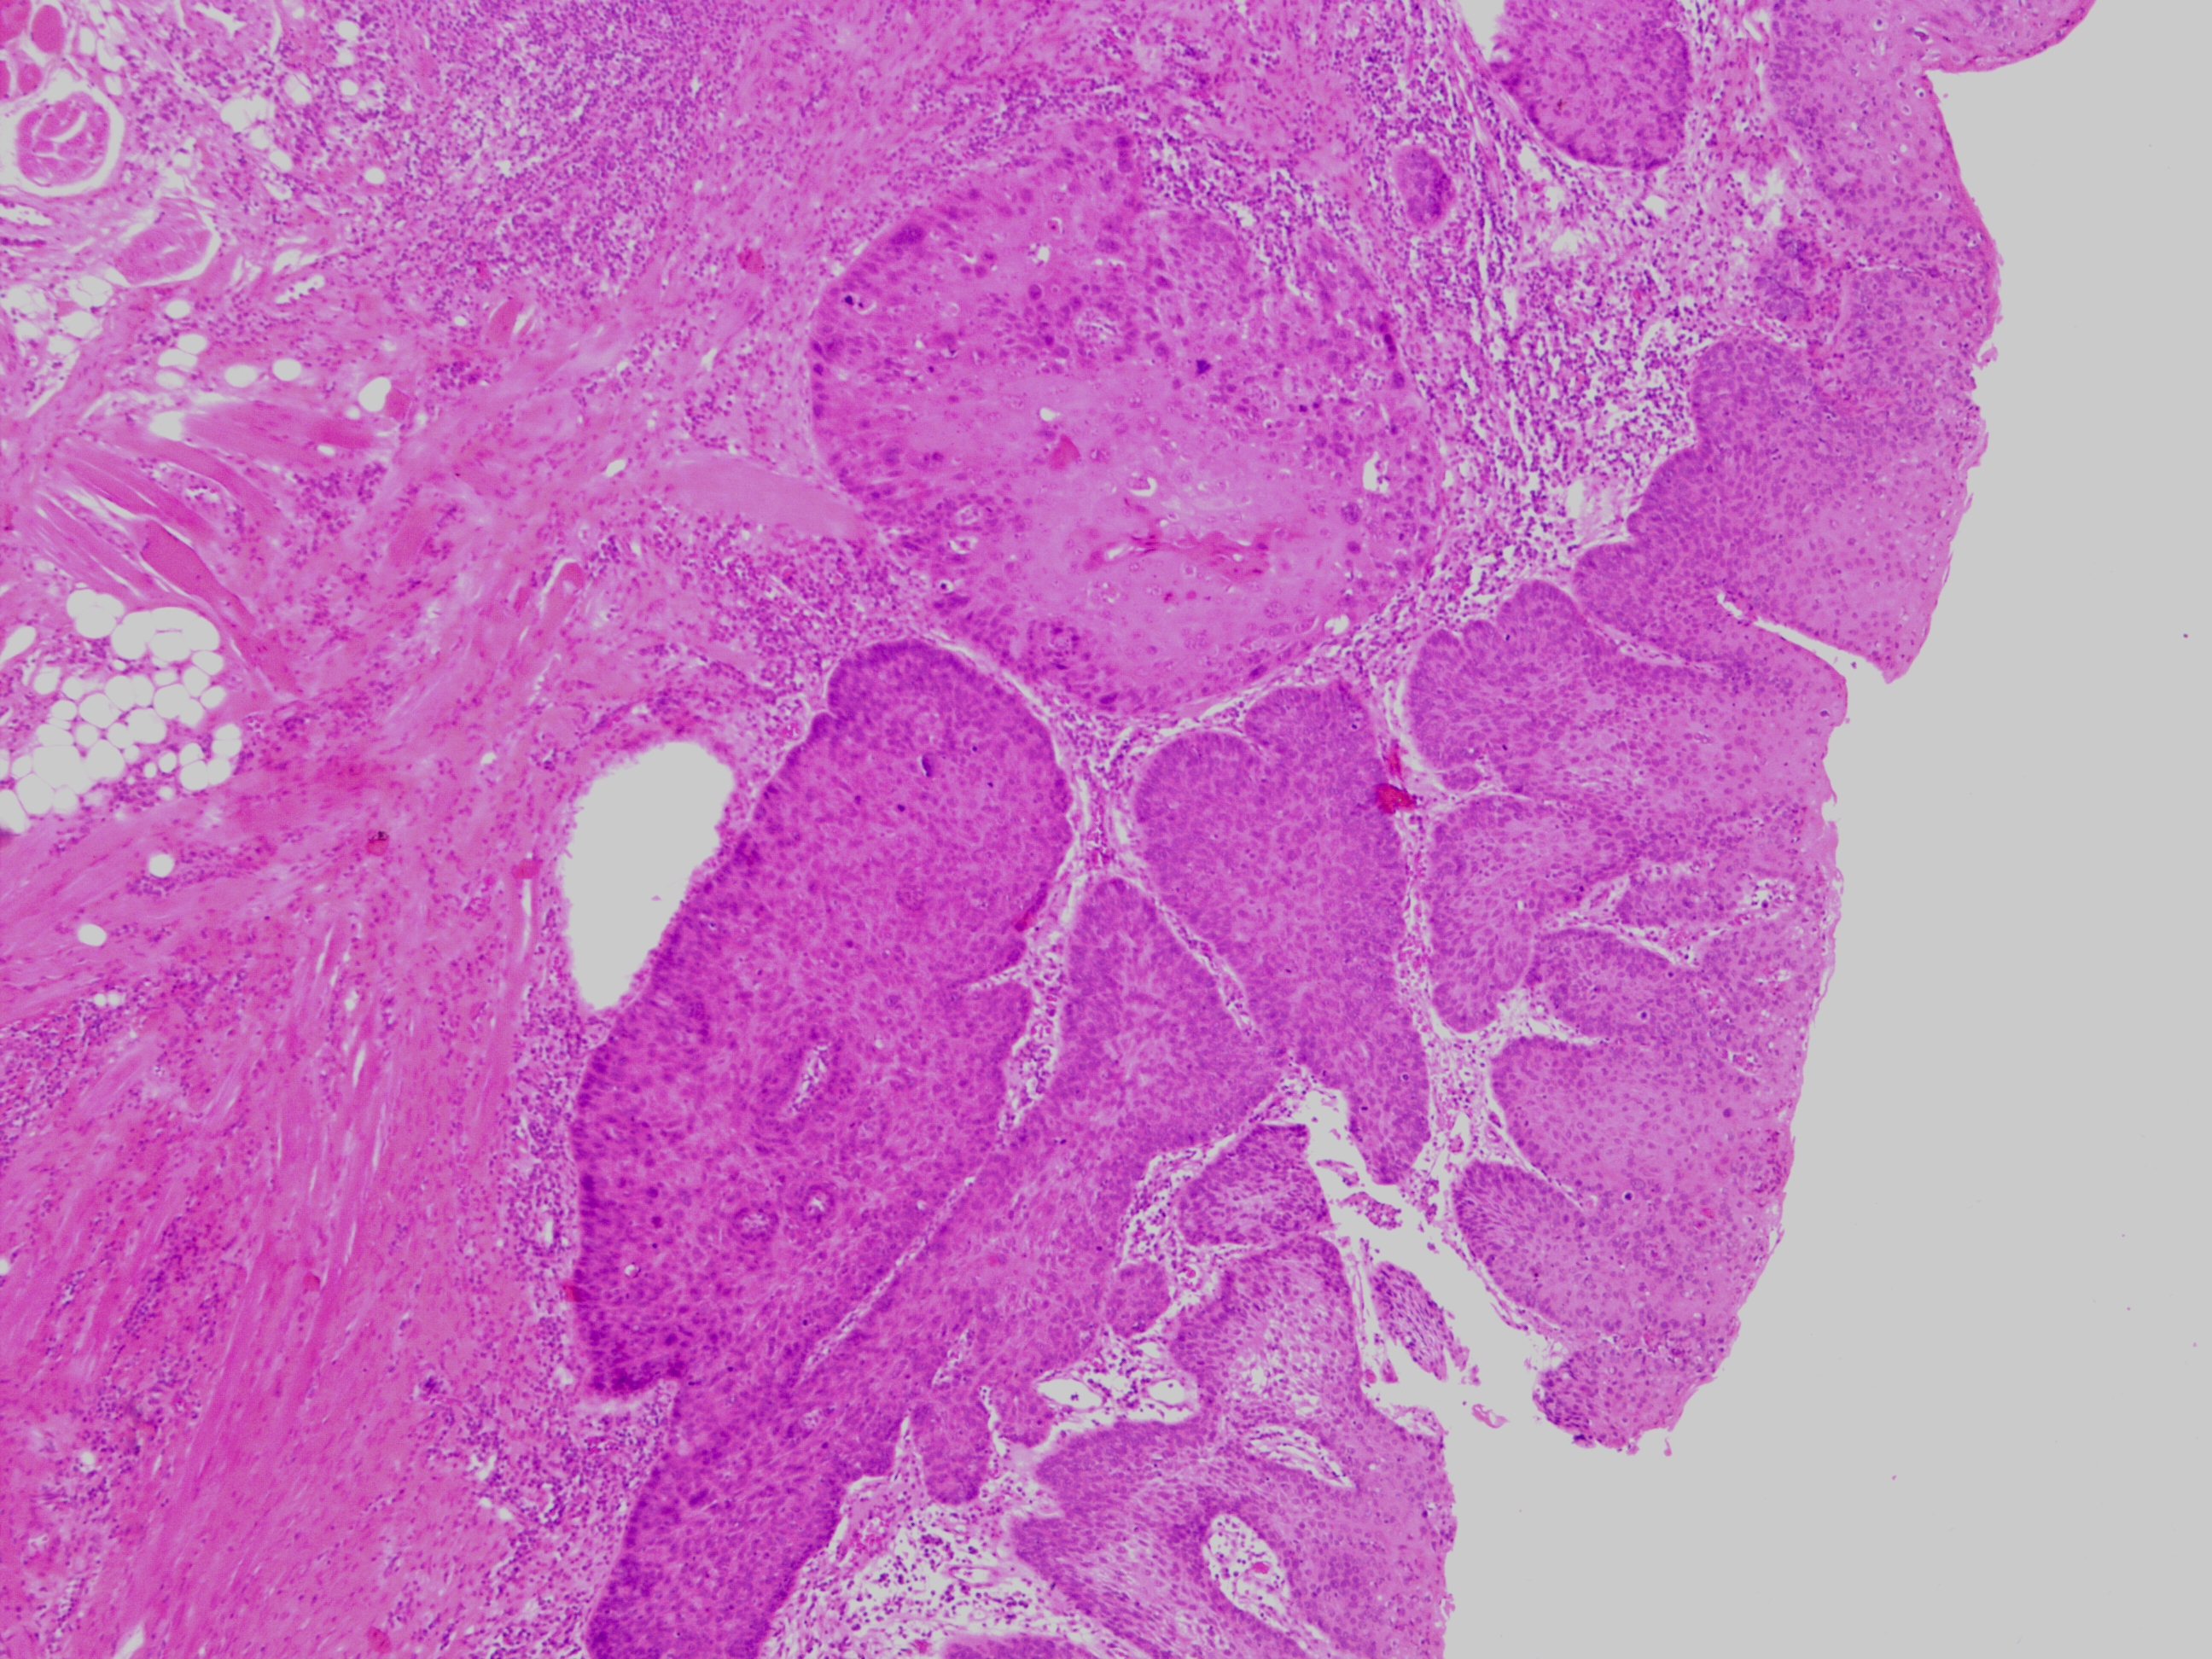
Figure 1. H&E, total magnification 40×.
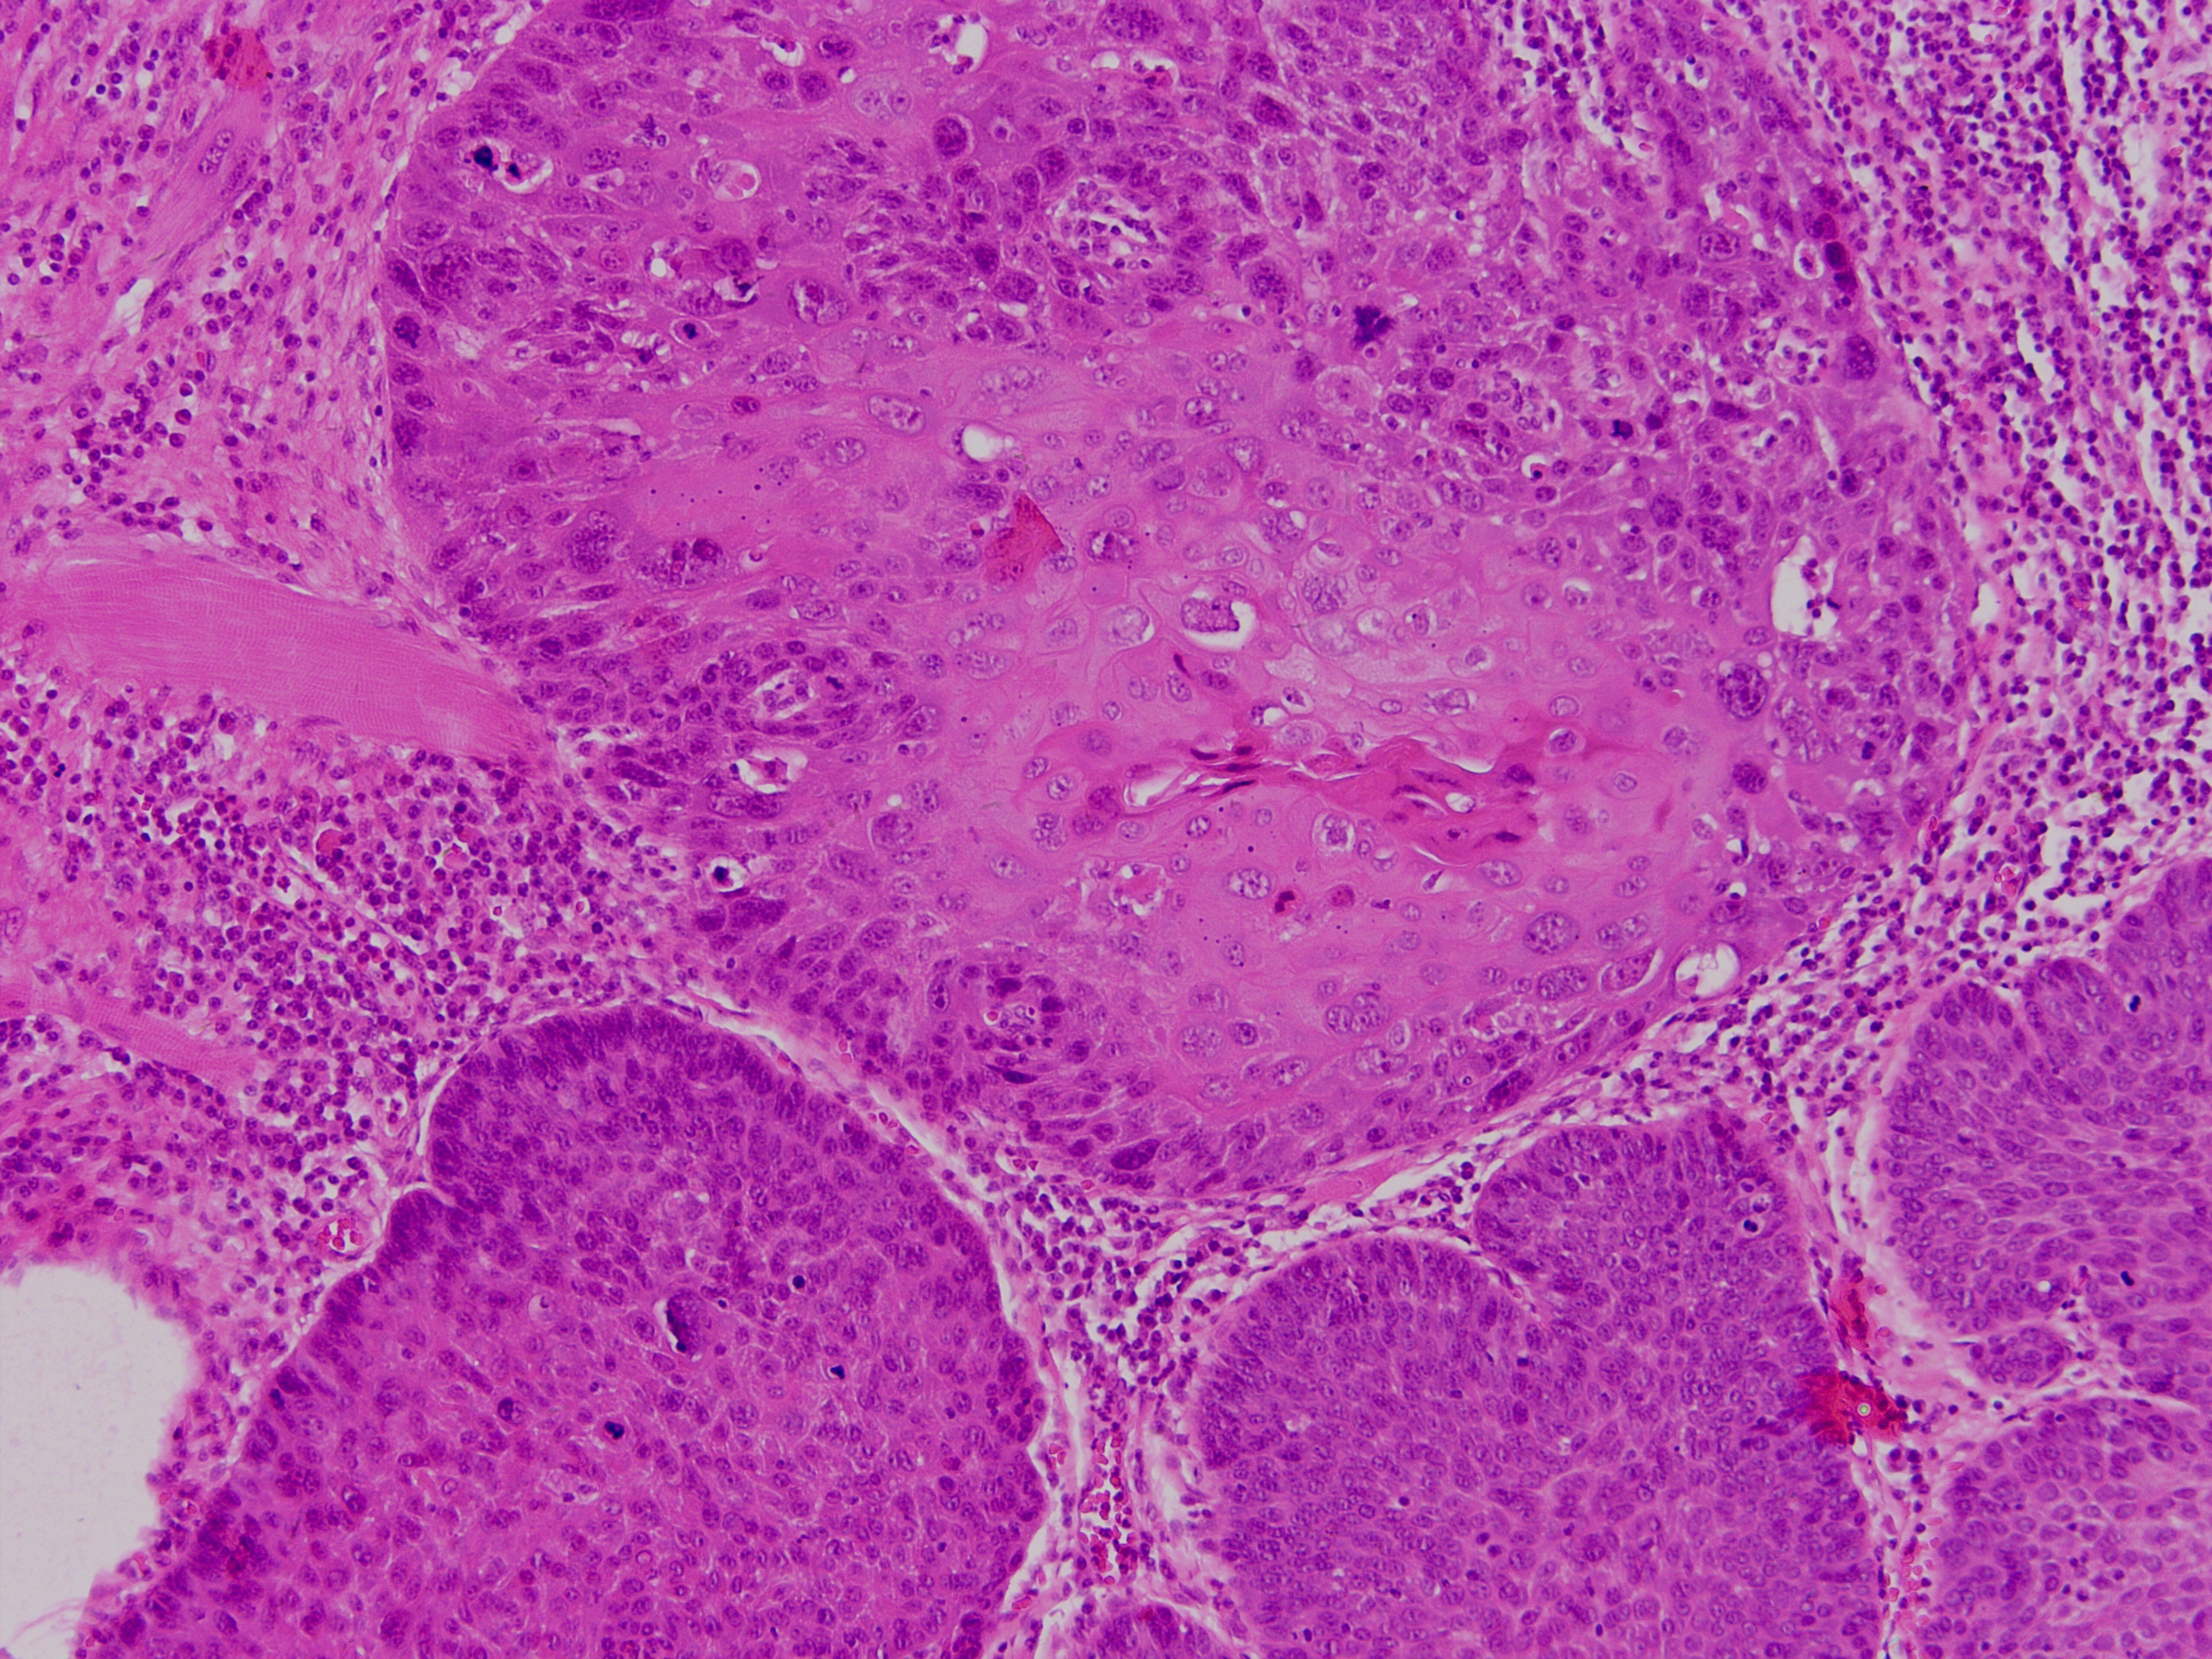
Figure 2. H&E, total magnification 100×.
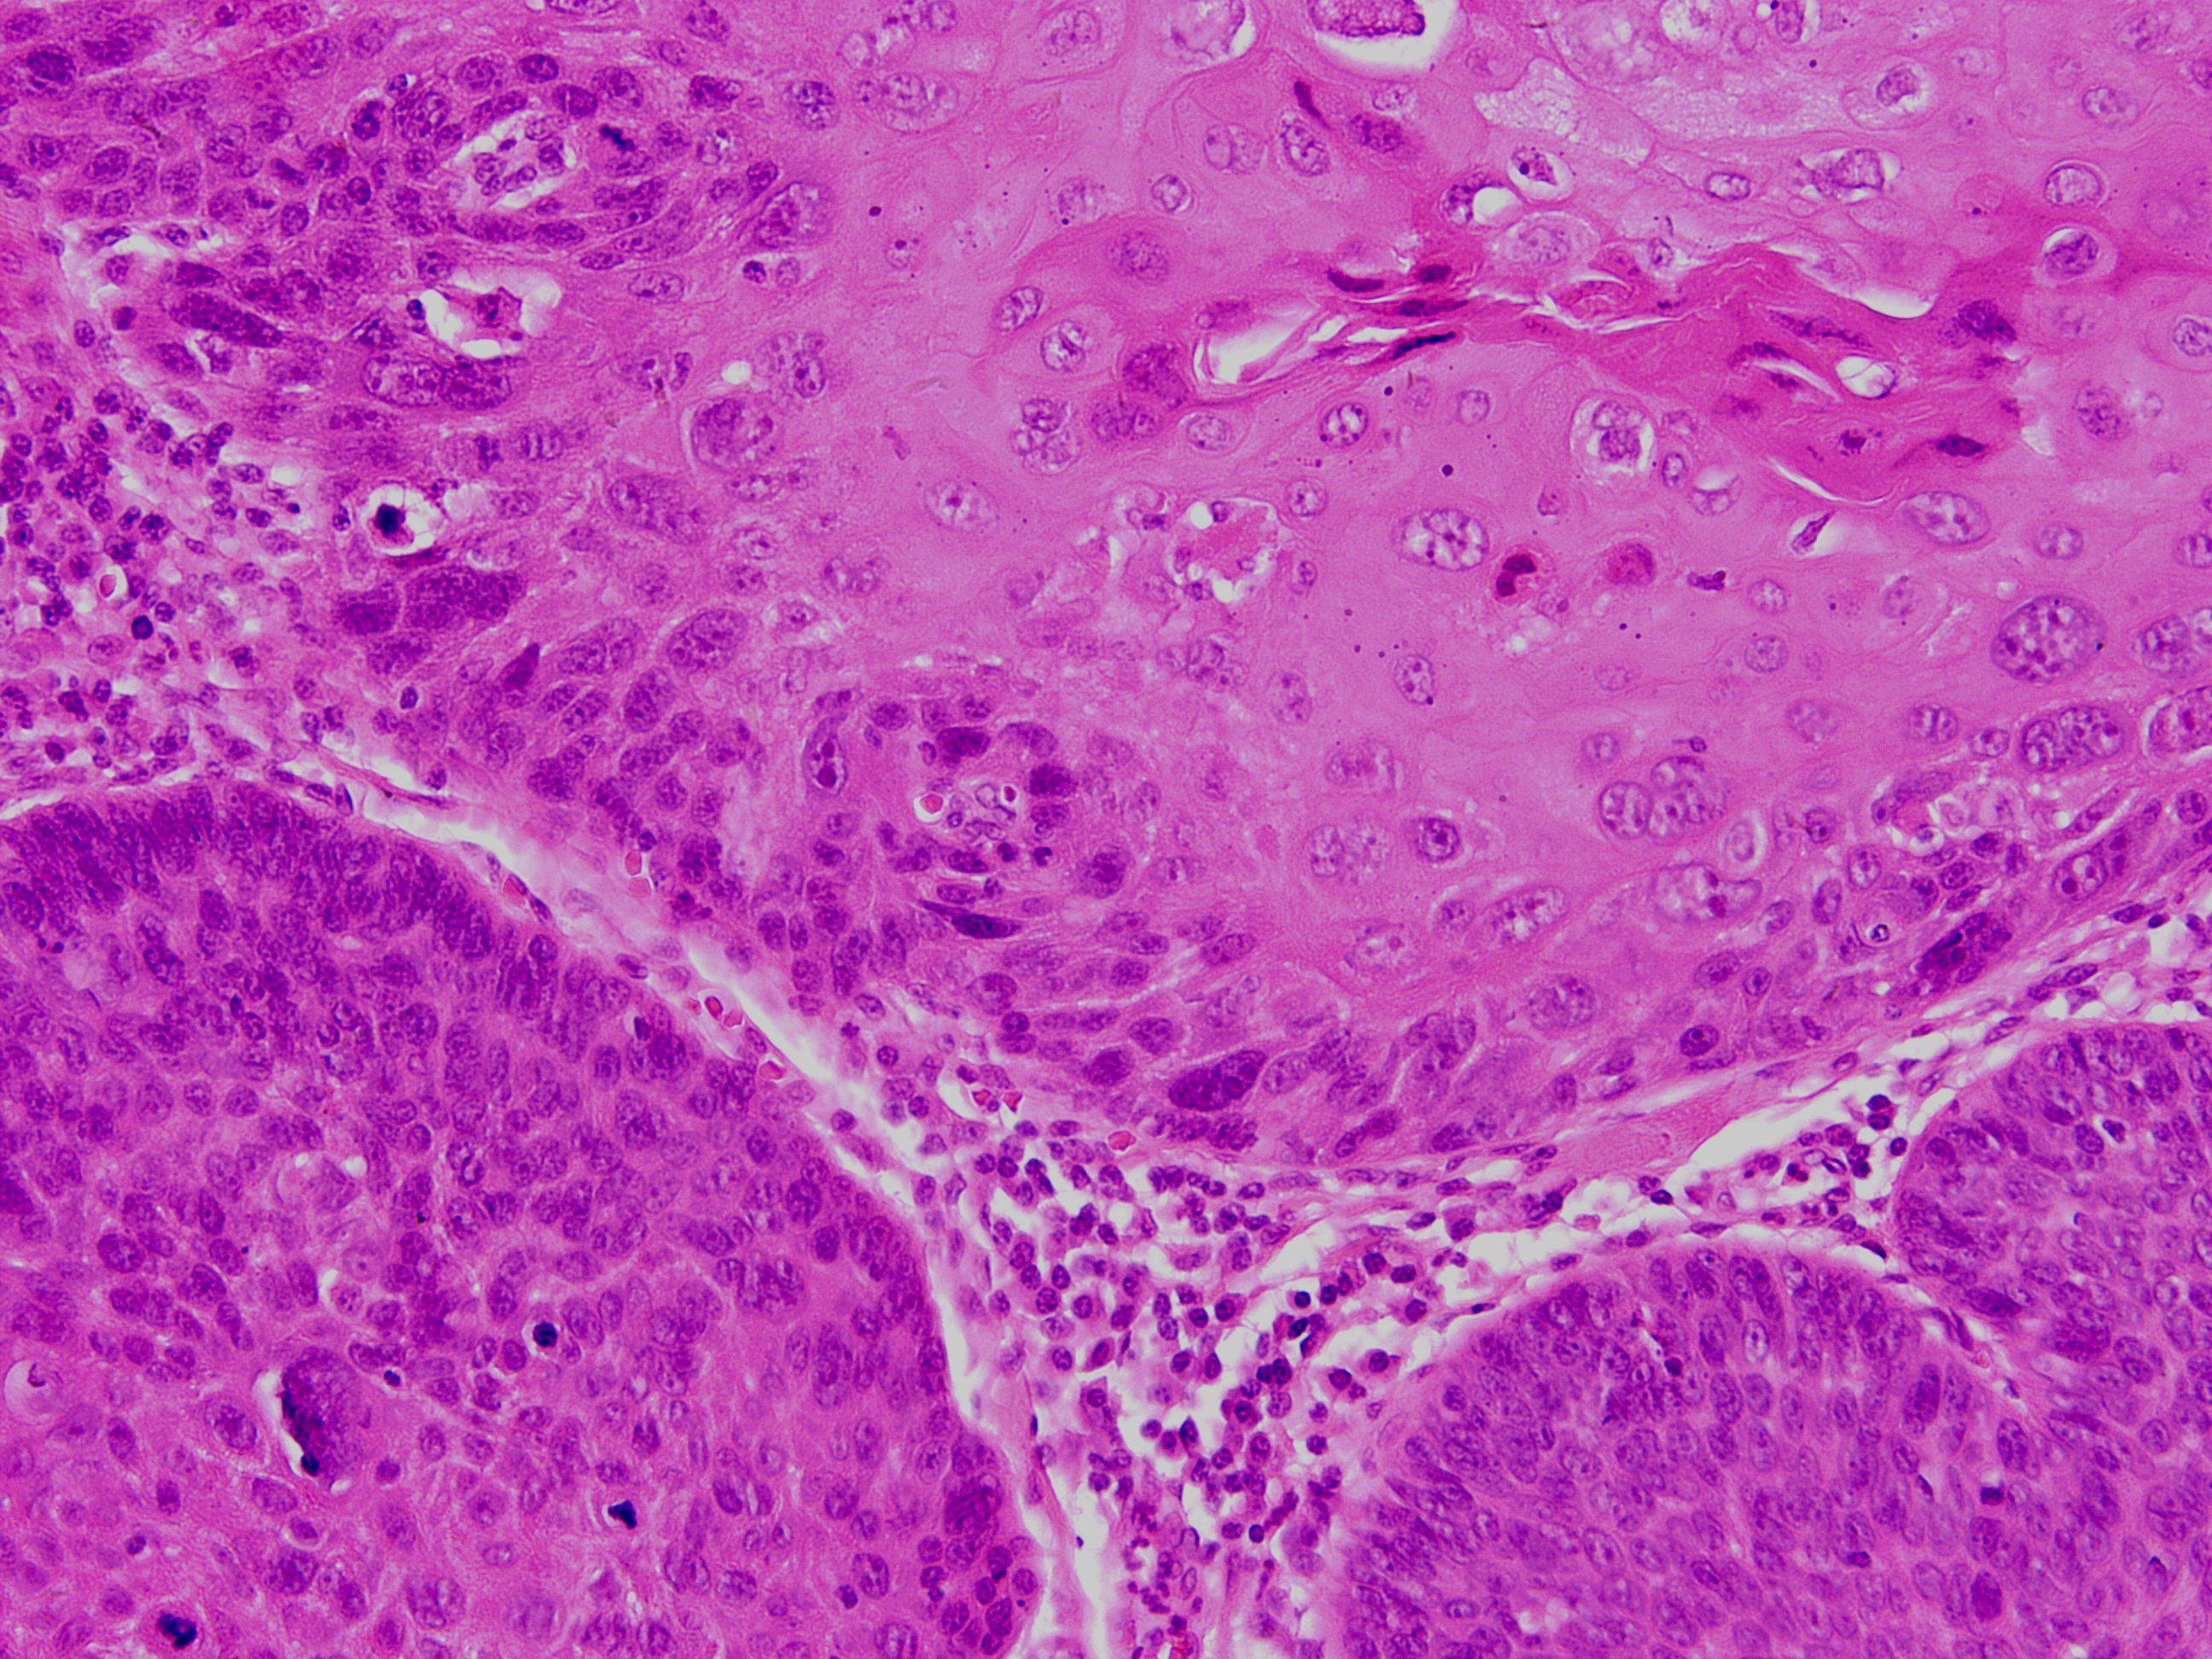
Figure 3. H&E, total magnification 200×.
Three microscope photos: a lesion removed from the tongue, stained with H&E, showing the central part of the tumor.
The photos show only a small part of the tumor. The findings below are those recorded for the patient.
The tumor was diagnosed as moderately differentiated squamous cell carcinoma (G2). There is no record of perineural invasion, vascular invasion or regional lymph node metastasis. The record gives the surgical margin as negative.